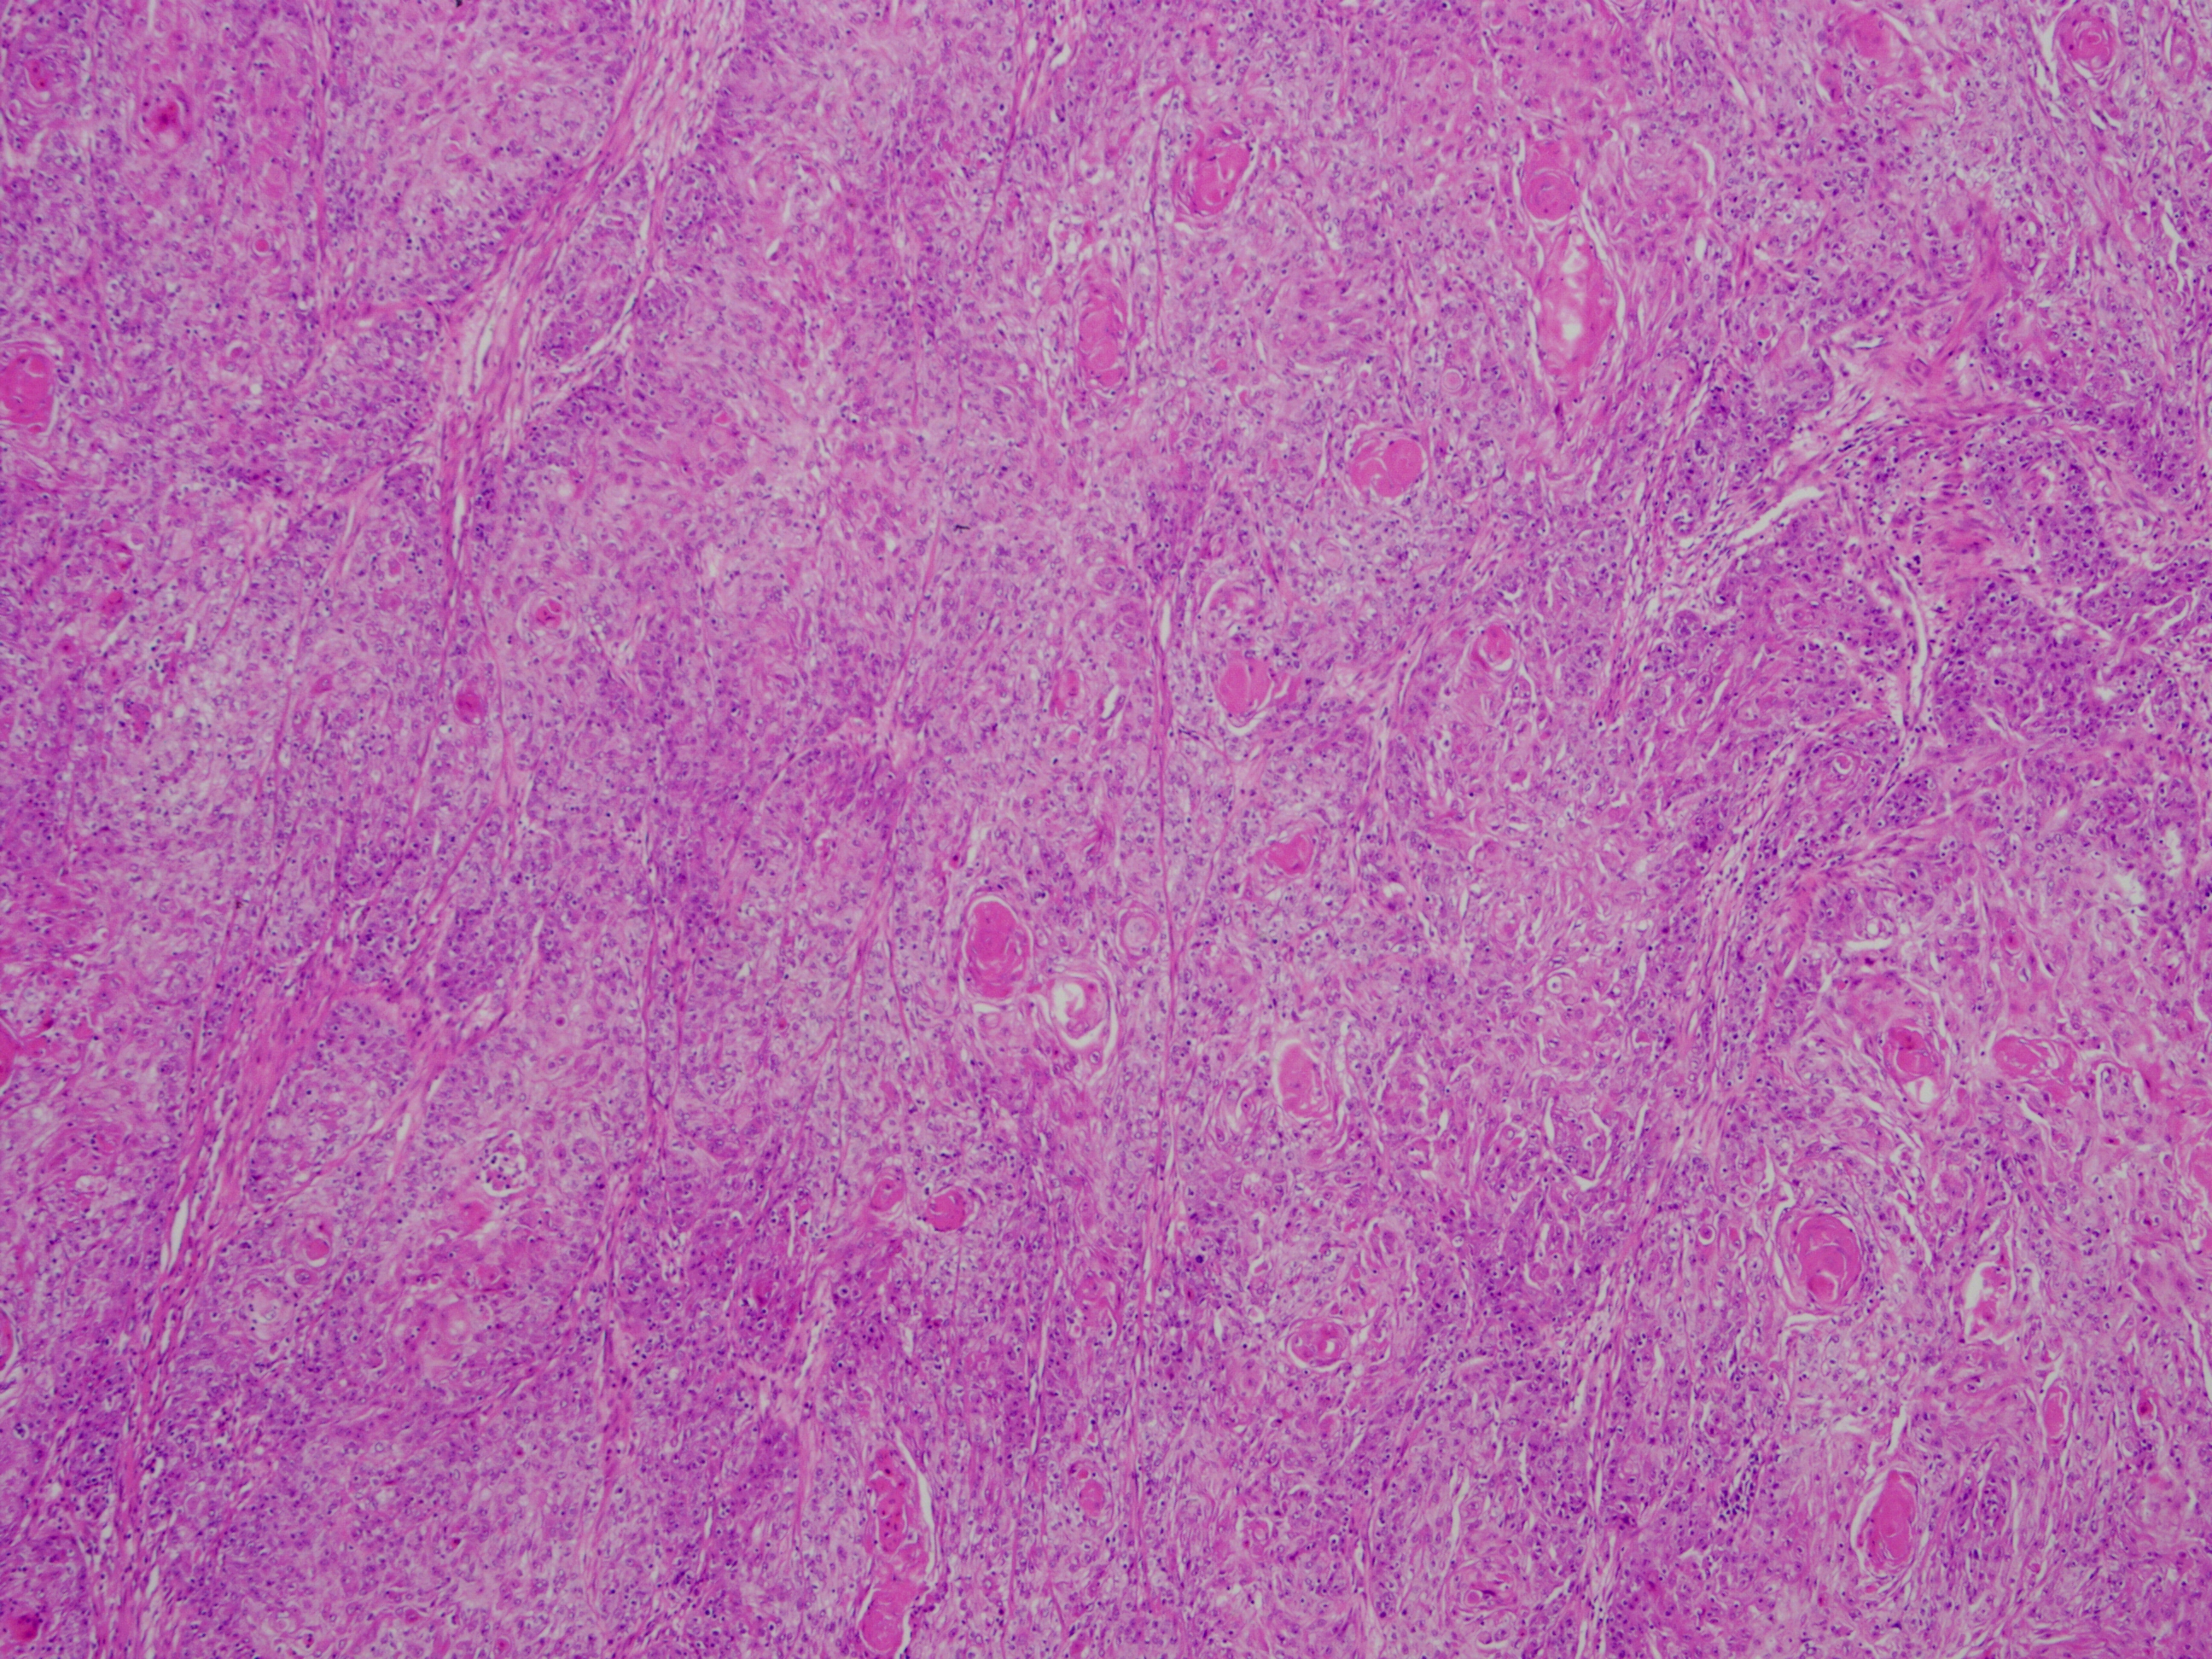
Figure 1. H&E, original magnification ×40.
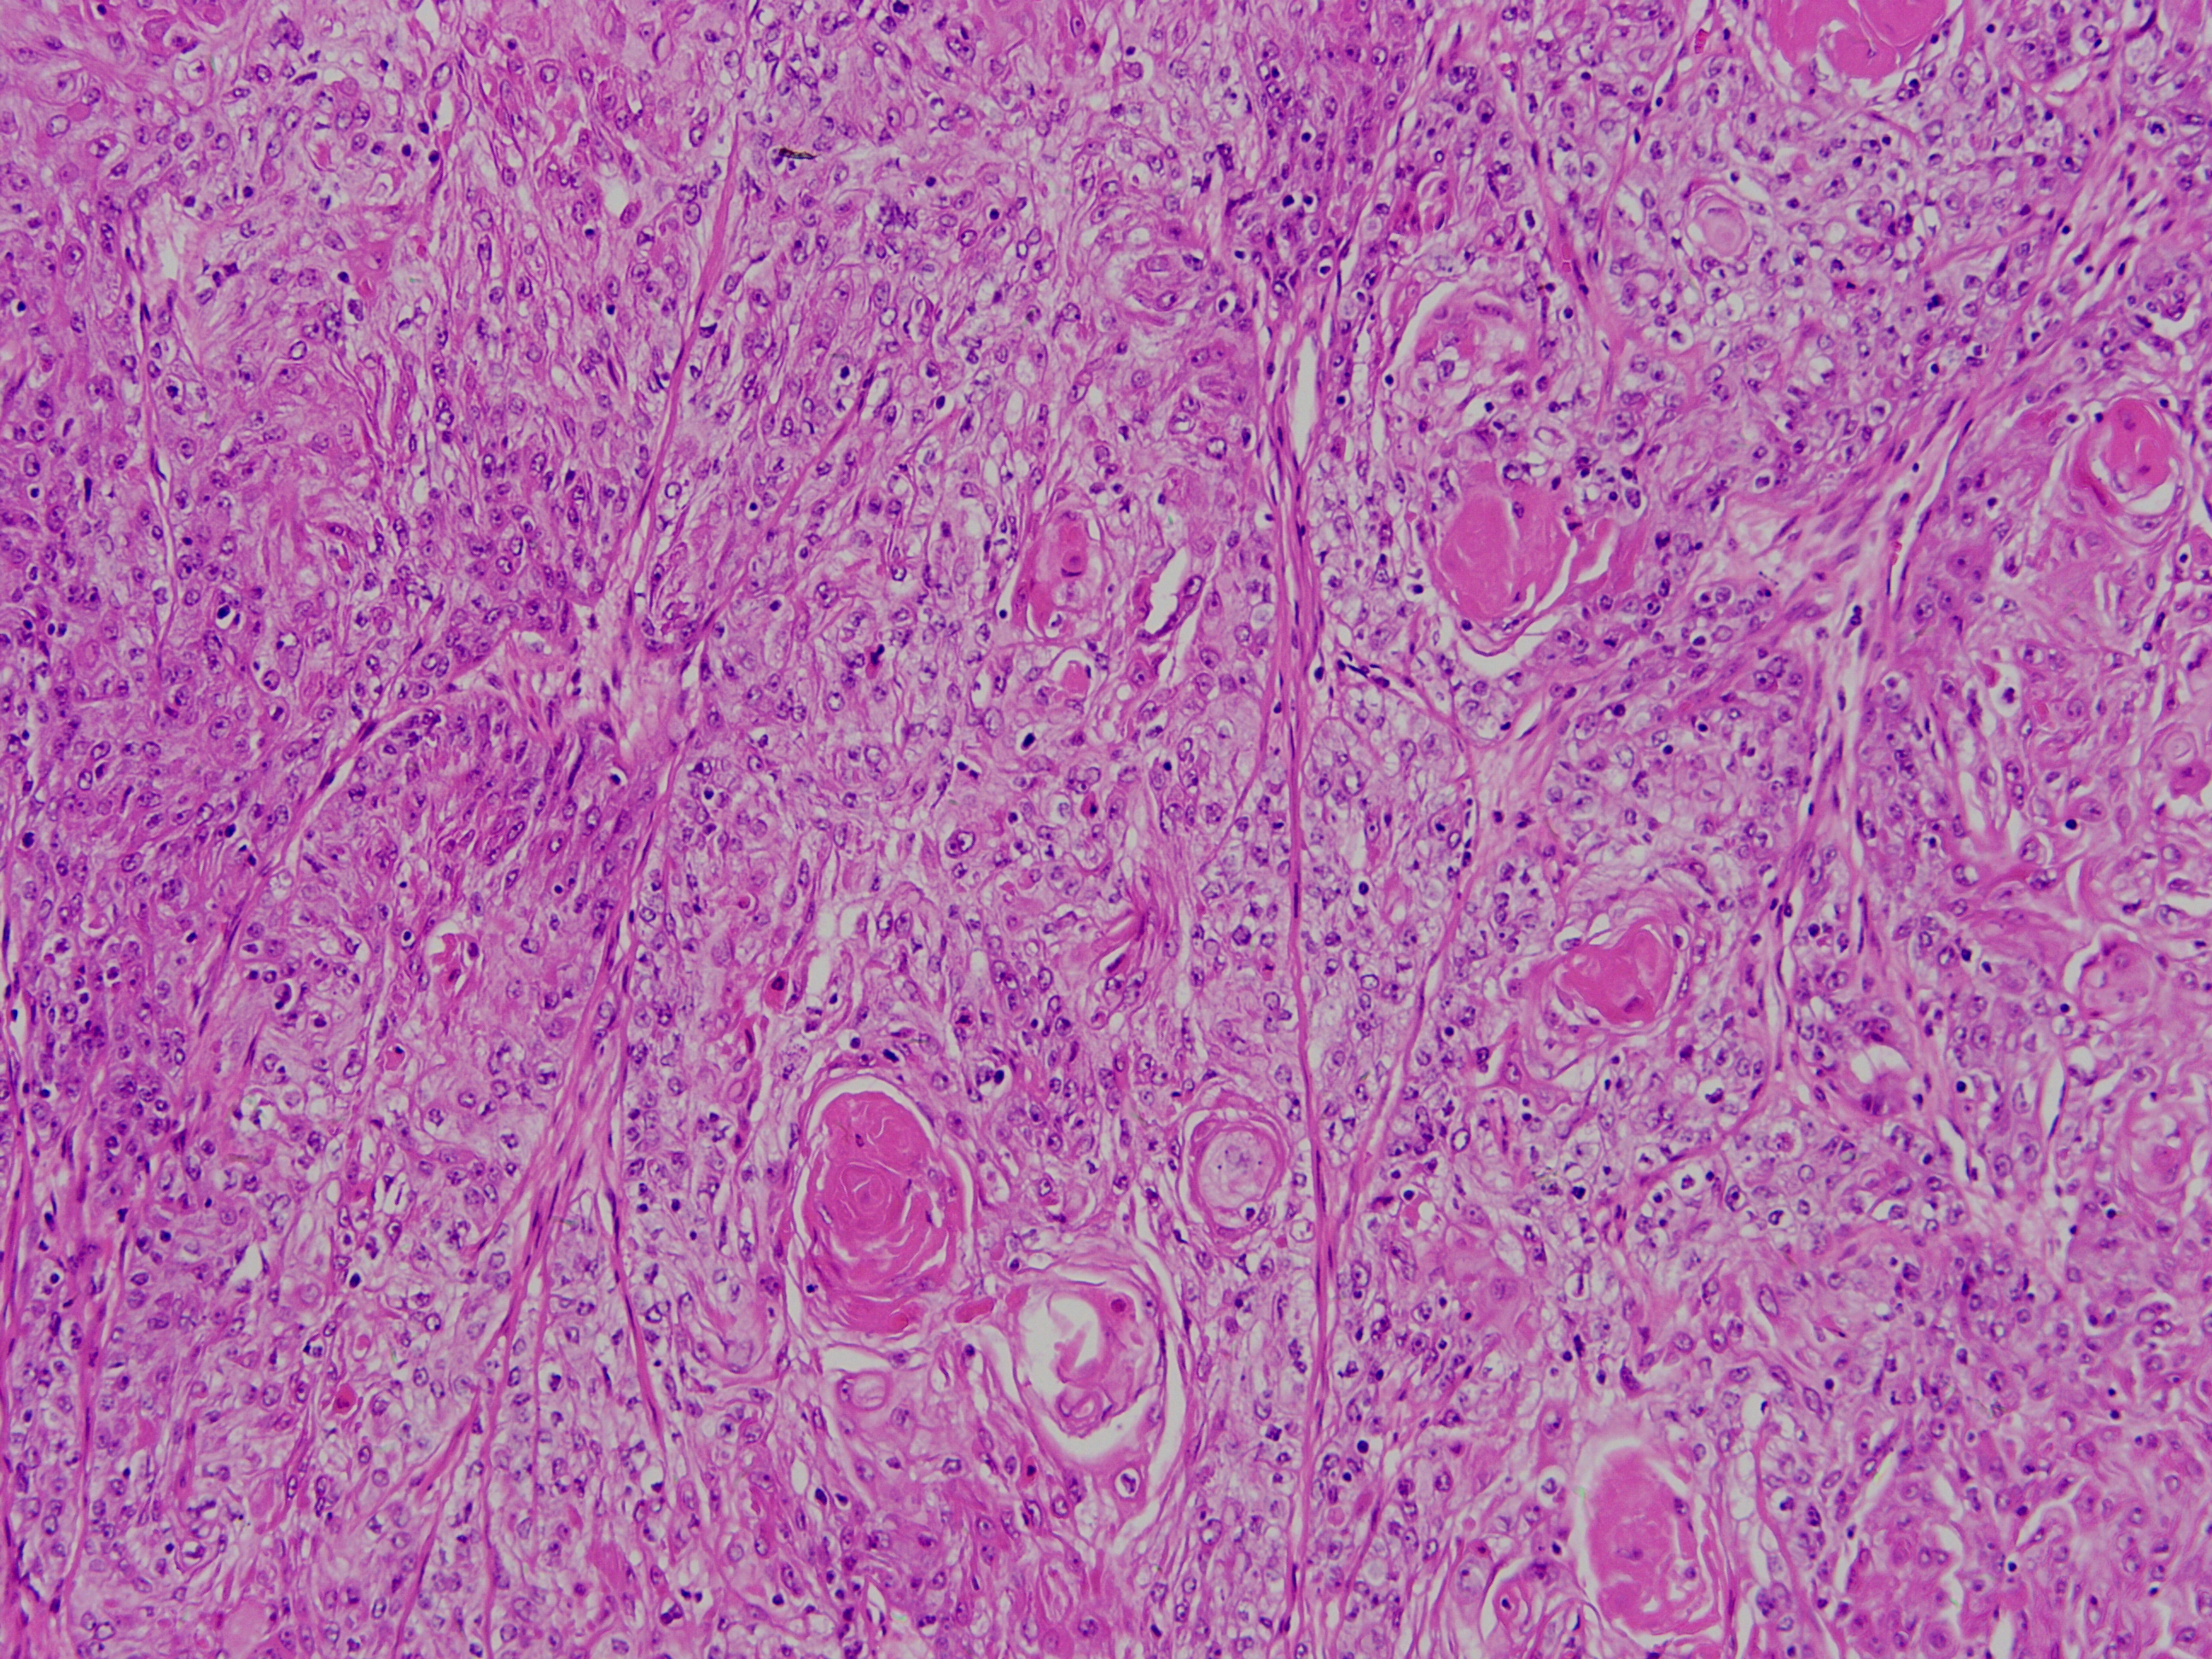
Figure 2. H&E, original magnification ×100.
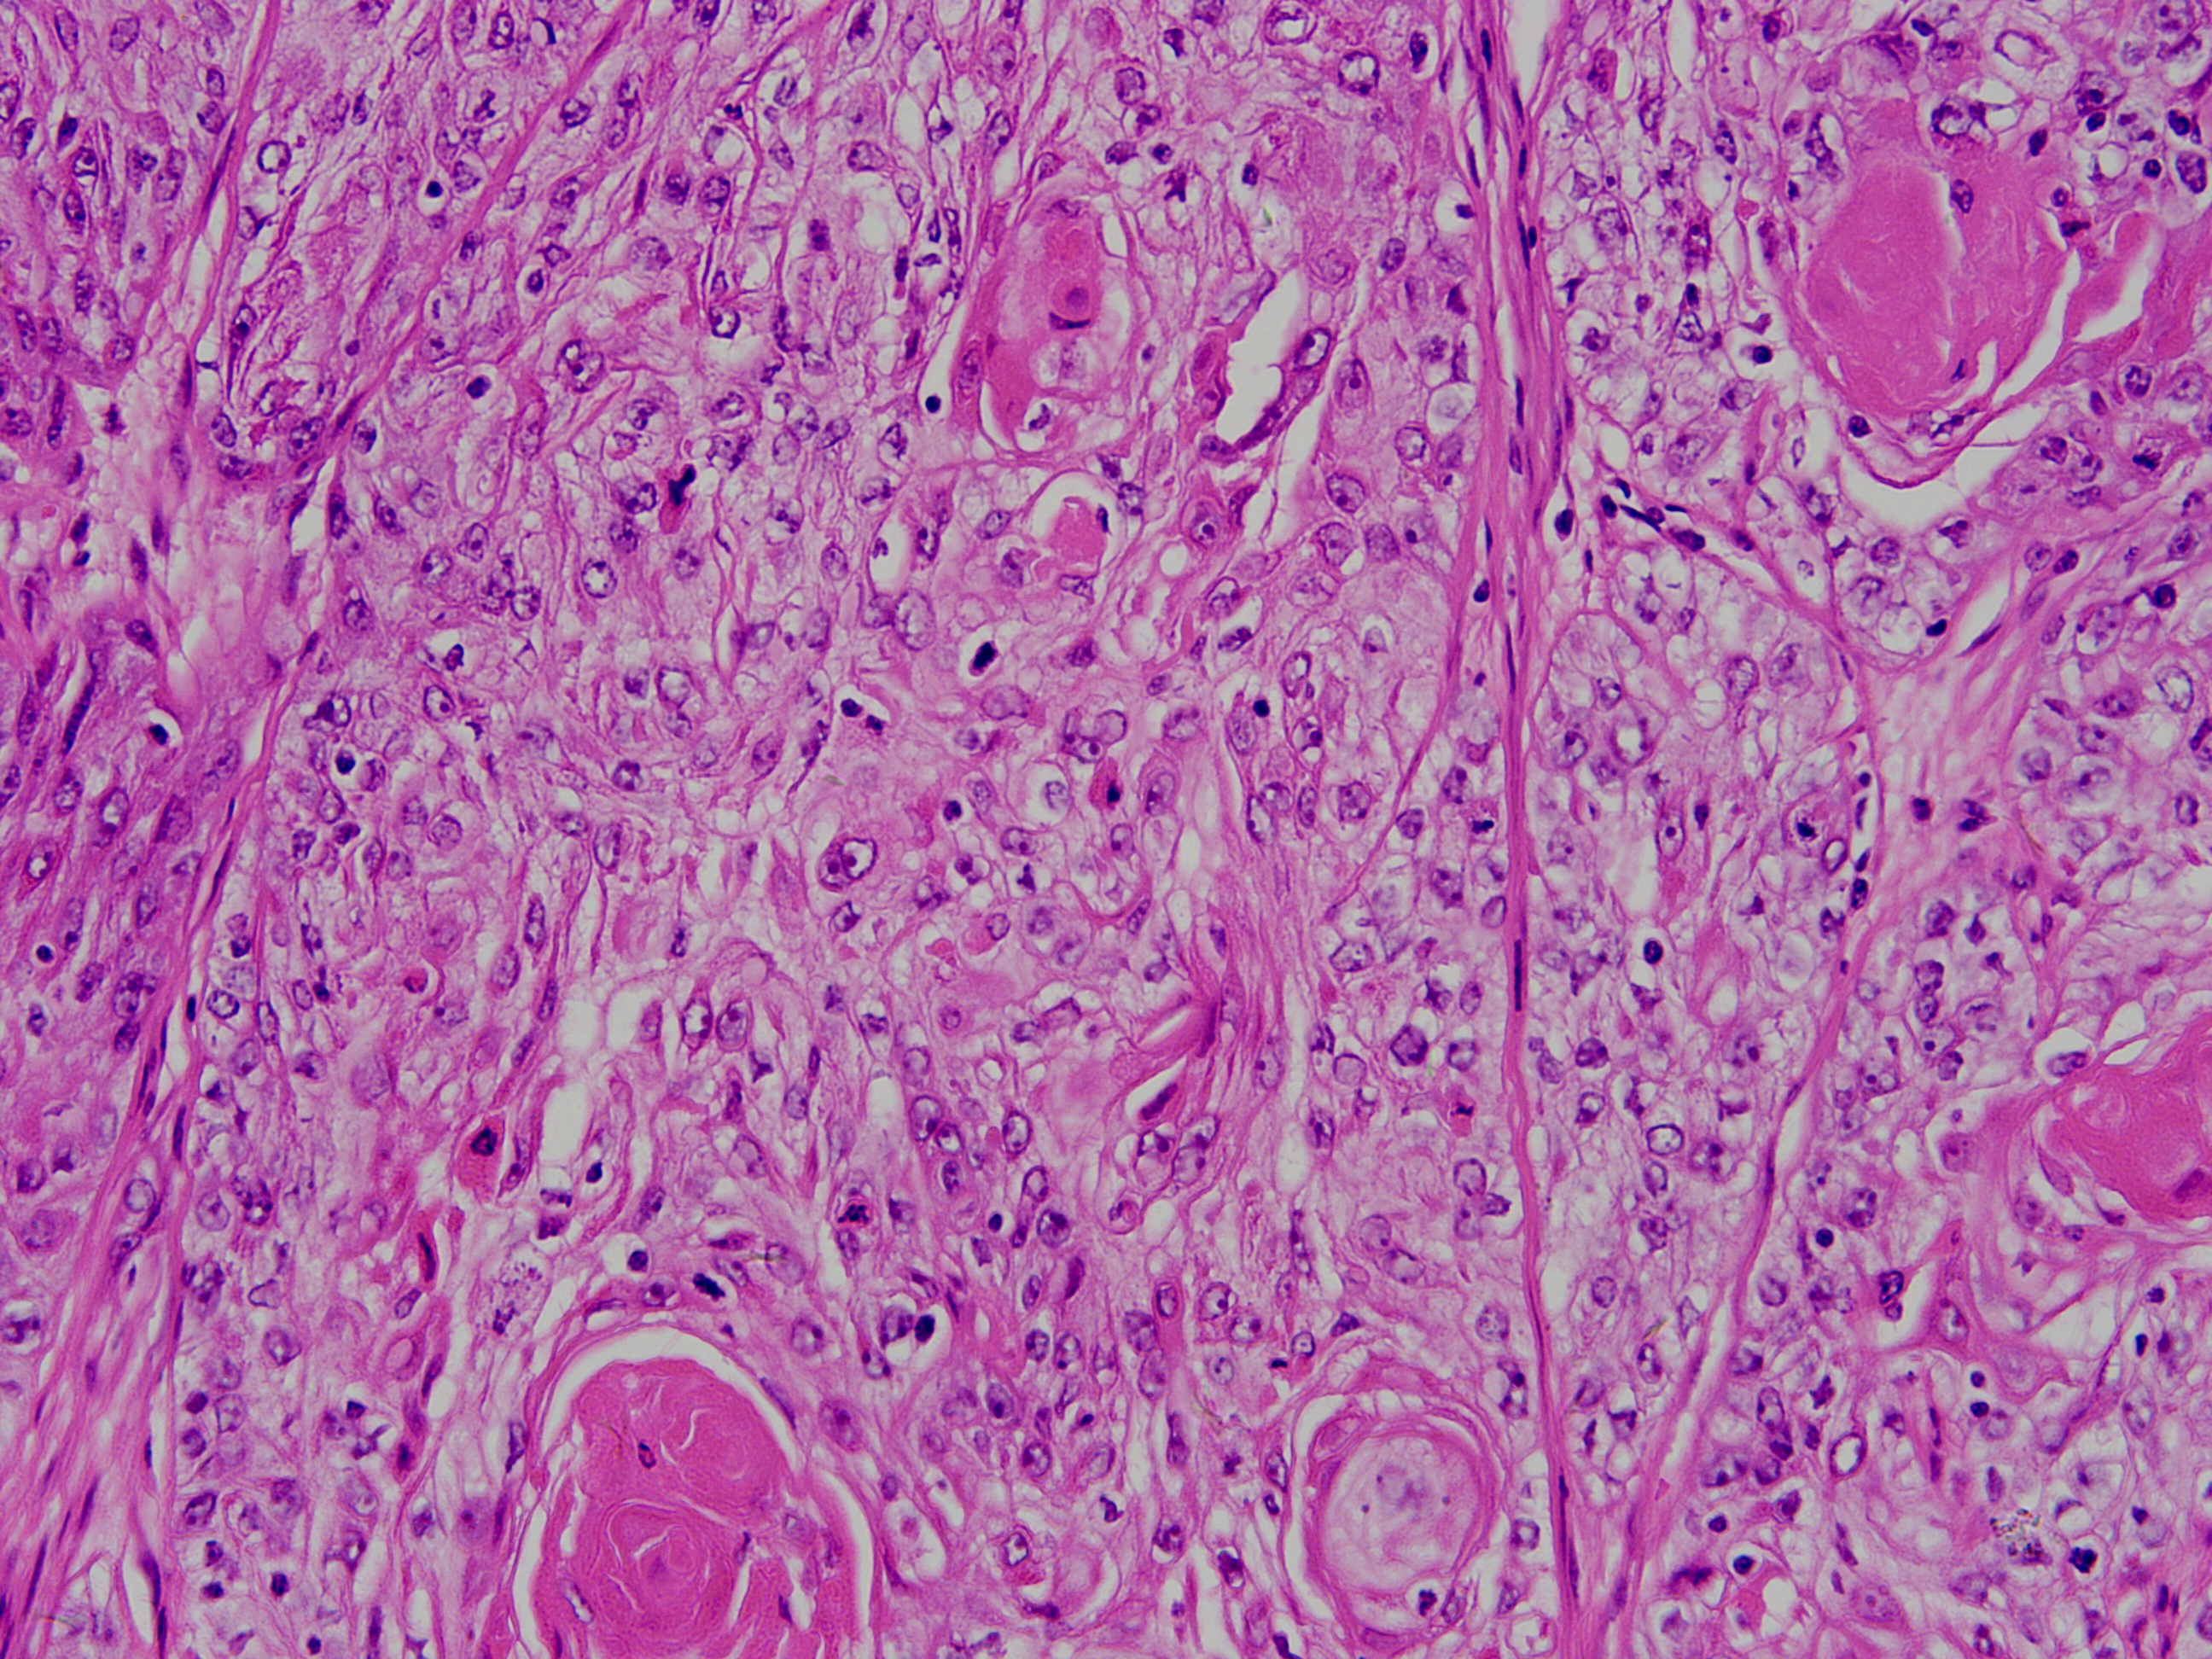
Figure 3. H&E, original magnification ×200.
H&E-stained tissue from a patient who had surgery for a lesion of the gingiva or jaw. The photos show the central part of the tumor.
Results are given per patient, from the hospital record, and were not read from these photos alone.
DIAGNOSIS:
Moderately differentiated squamous cell carcinoma (G2).
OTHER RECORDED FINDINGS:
The record also documents metastasis to head and neck lymph nodes. The record does not list vascular invasion or perineural invasion. The surgical margin was recorded as clear of tumor.